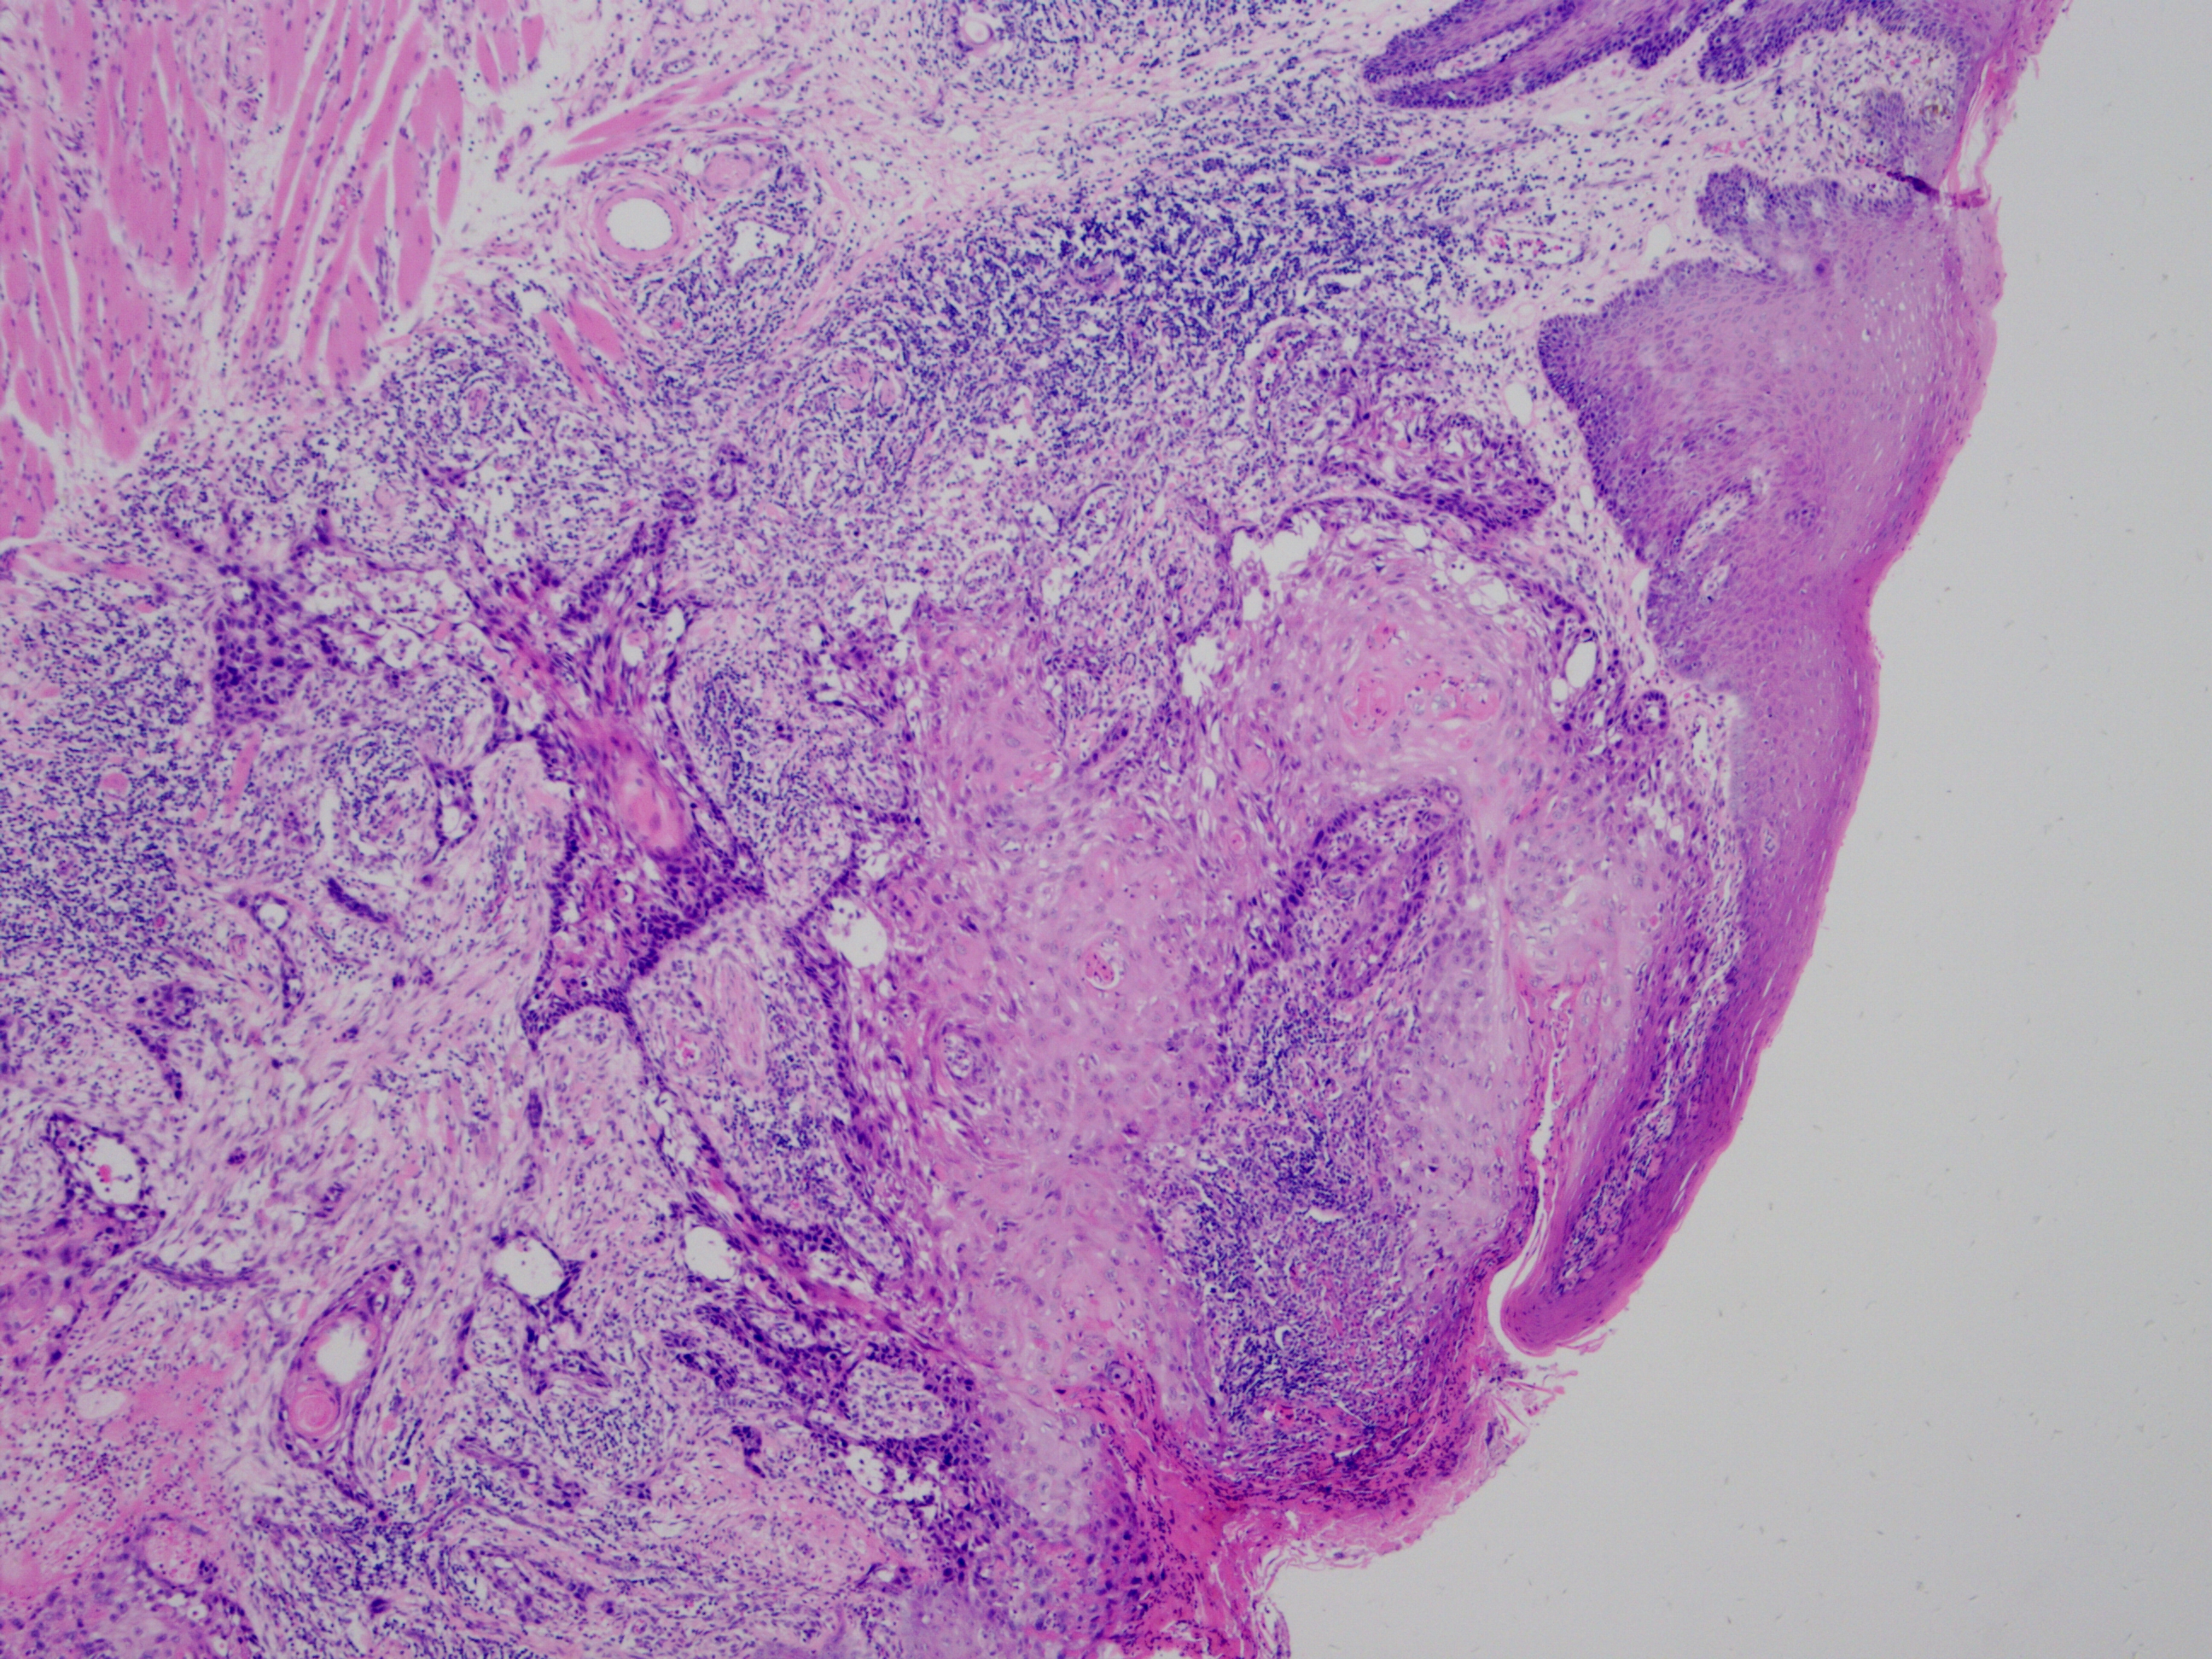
Image 1: H&E stain, original magnification x40.
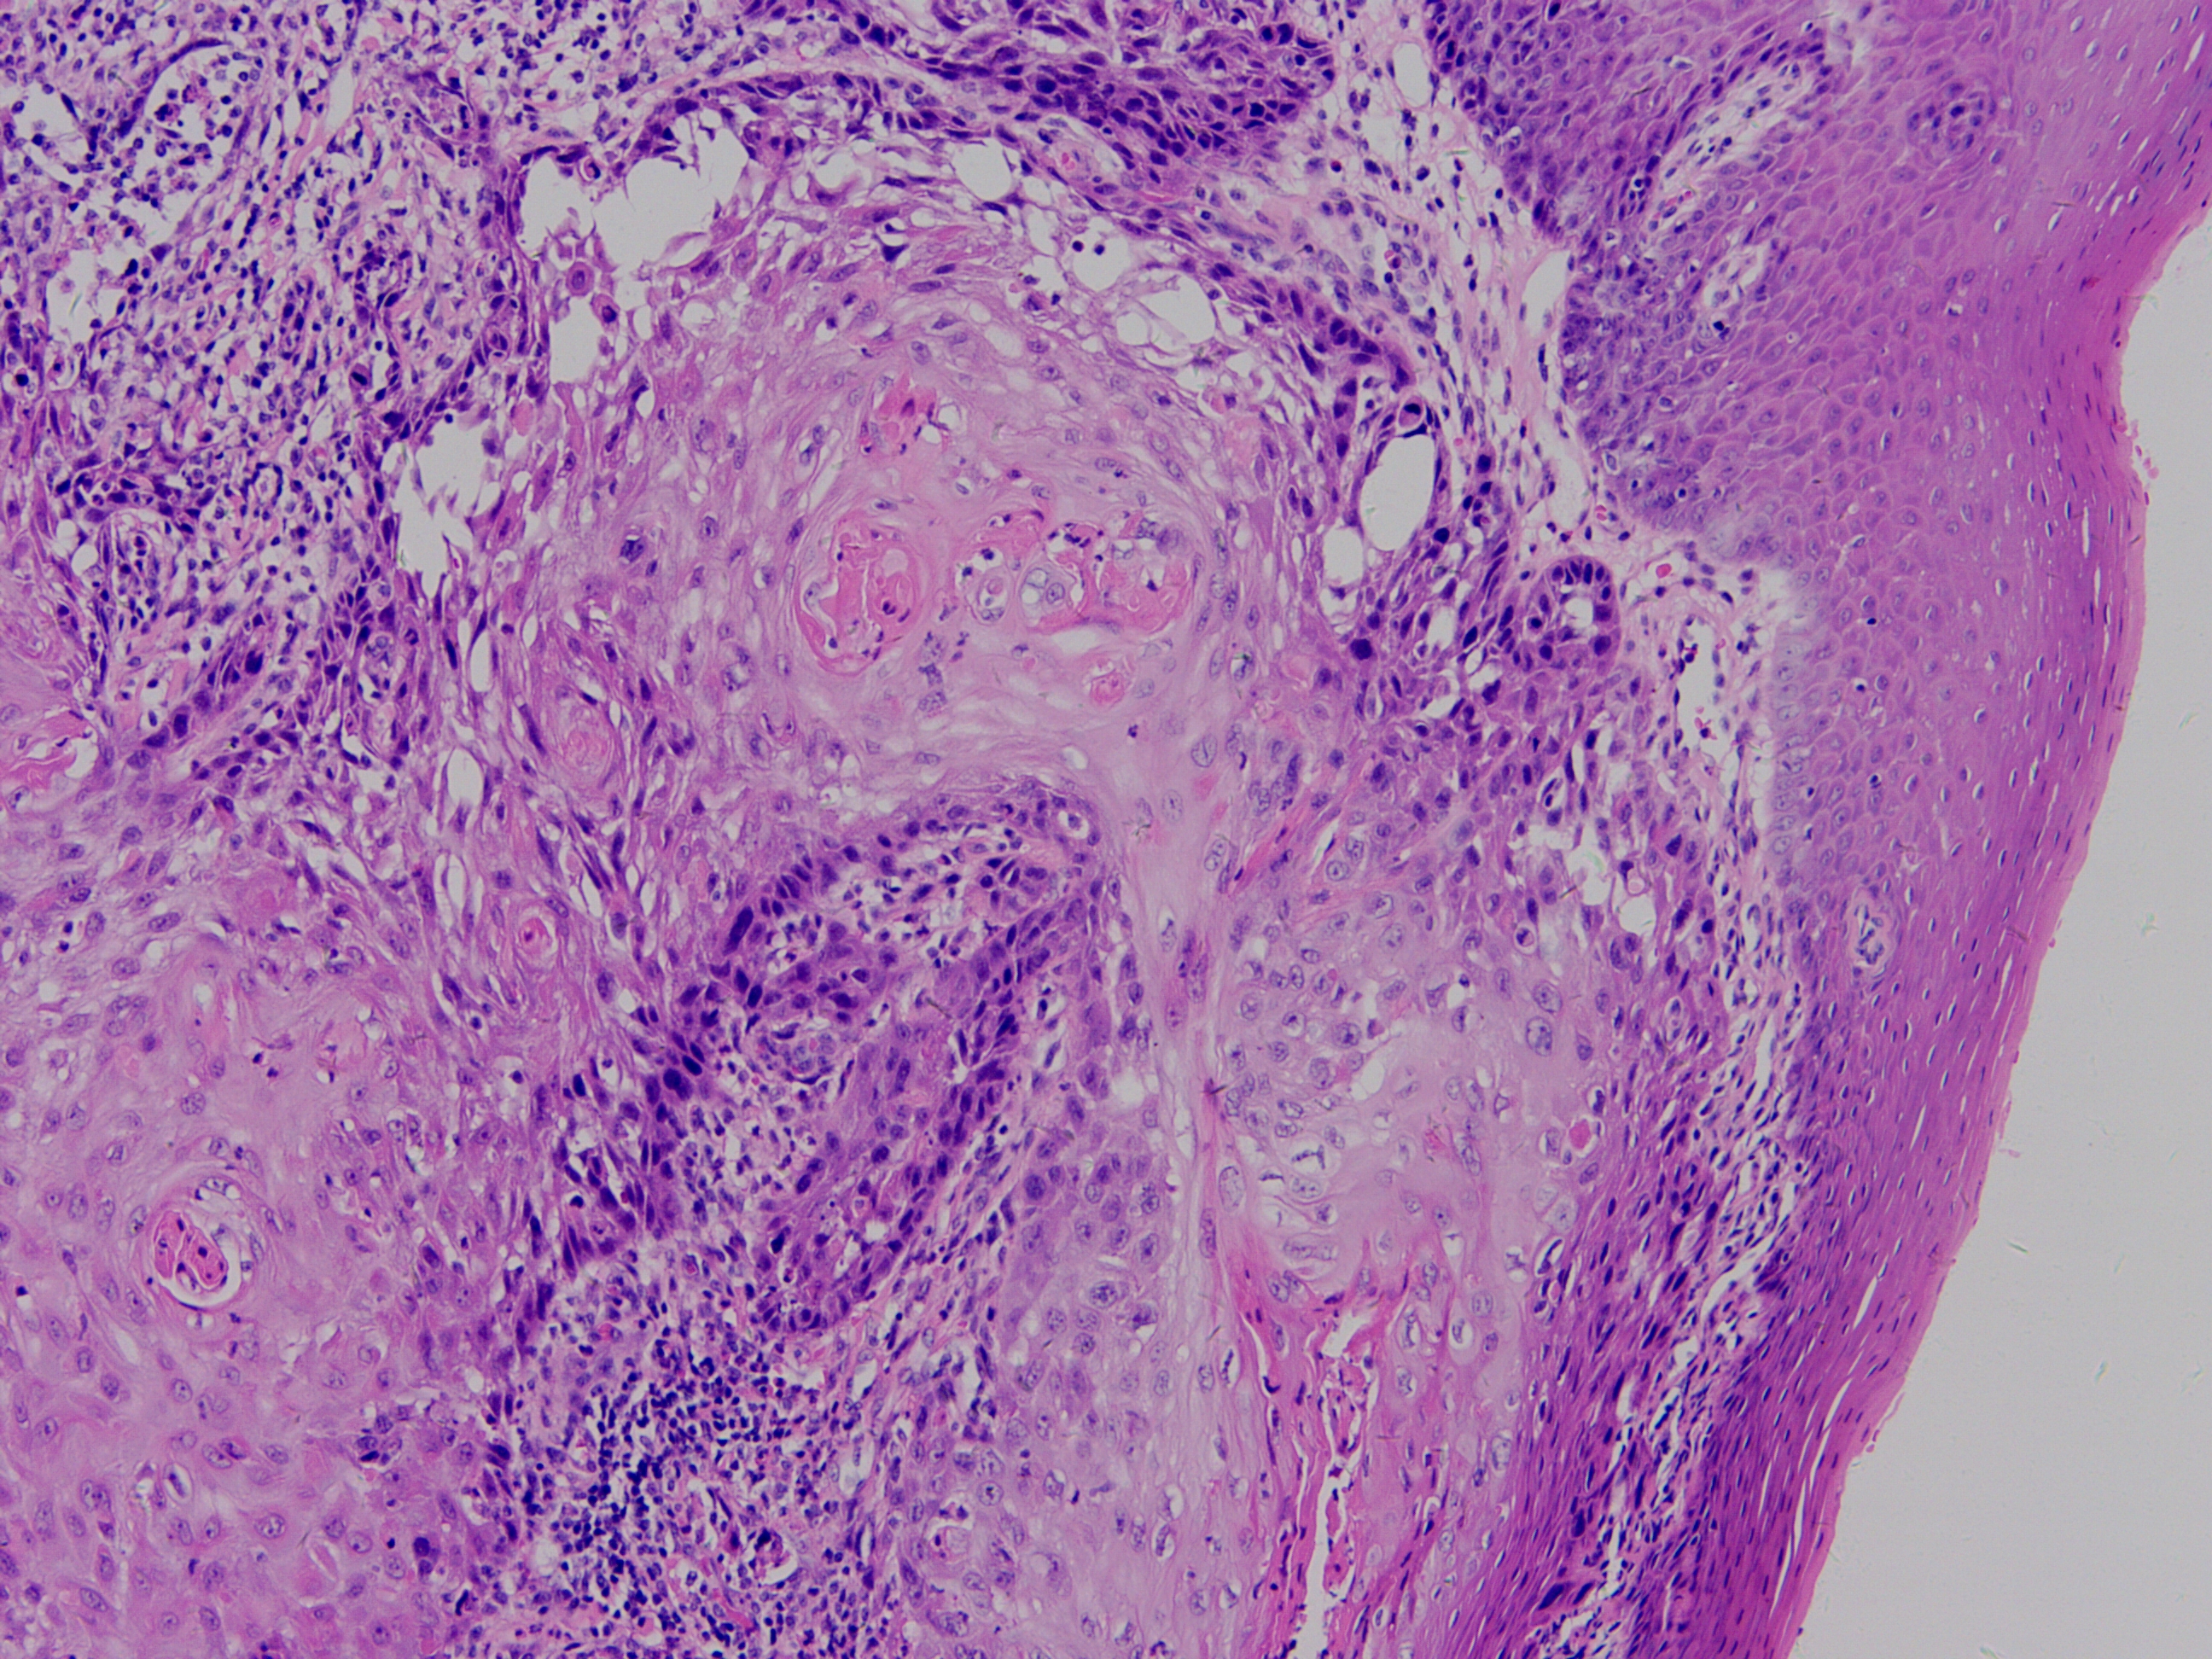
Image 2: H&E stain, original magnification x100.
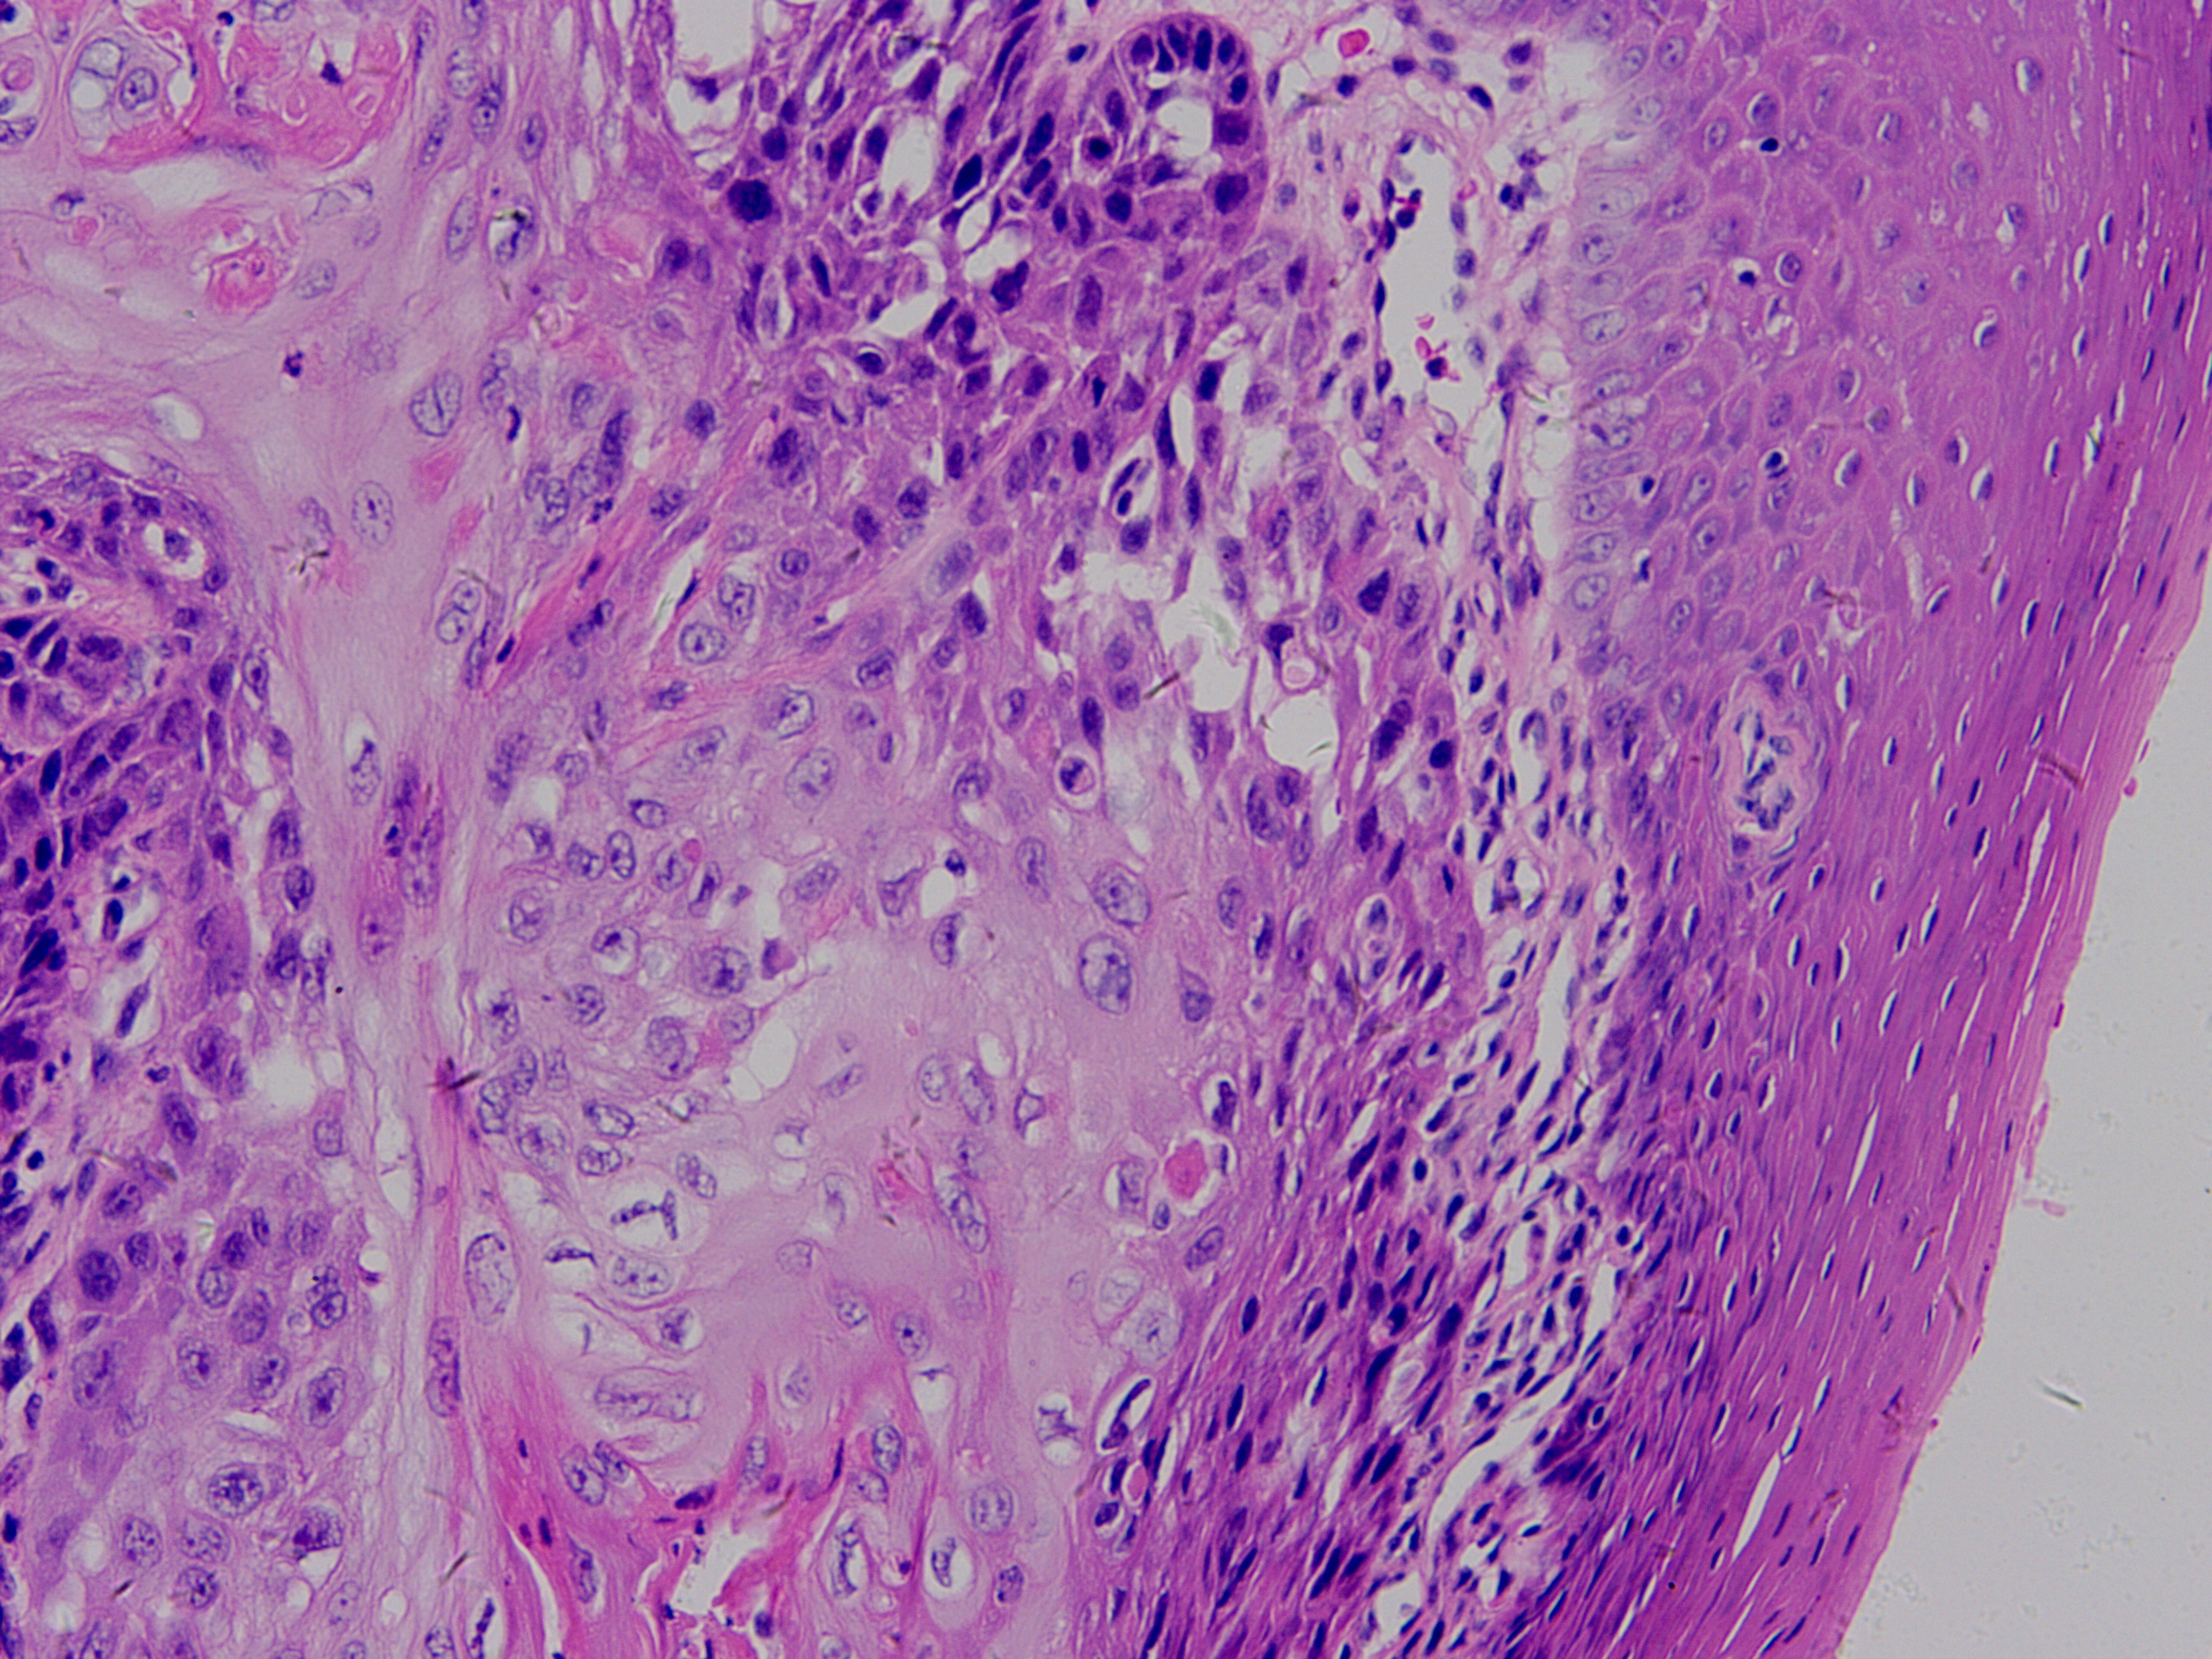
Image 3: H&E stain, original magnification x200.
Three microscope photos: a lesion removed from the tongue, stained with H&E, showing the tumor.
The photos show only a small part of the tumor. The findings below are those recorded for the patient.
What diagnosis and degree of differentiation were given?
Oral squamous cell carcinoma, moderately differentiated.
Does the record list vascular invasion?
No.
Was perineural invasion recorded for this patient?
No.
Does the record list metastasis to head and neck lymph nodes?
No.
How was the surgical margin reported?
Clear of tumor.